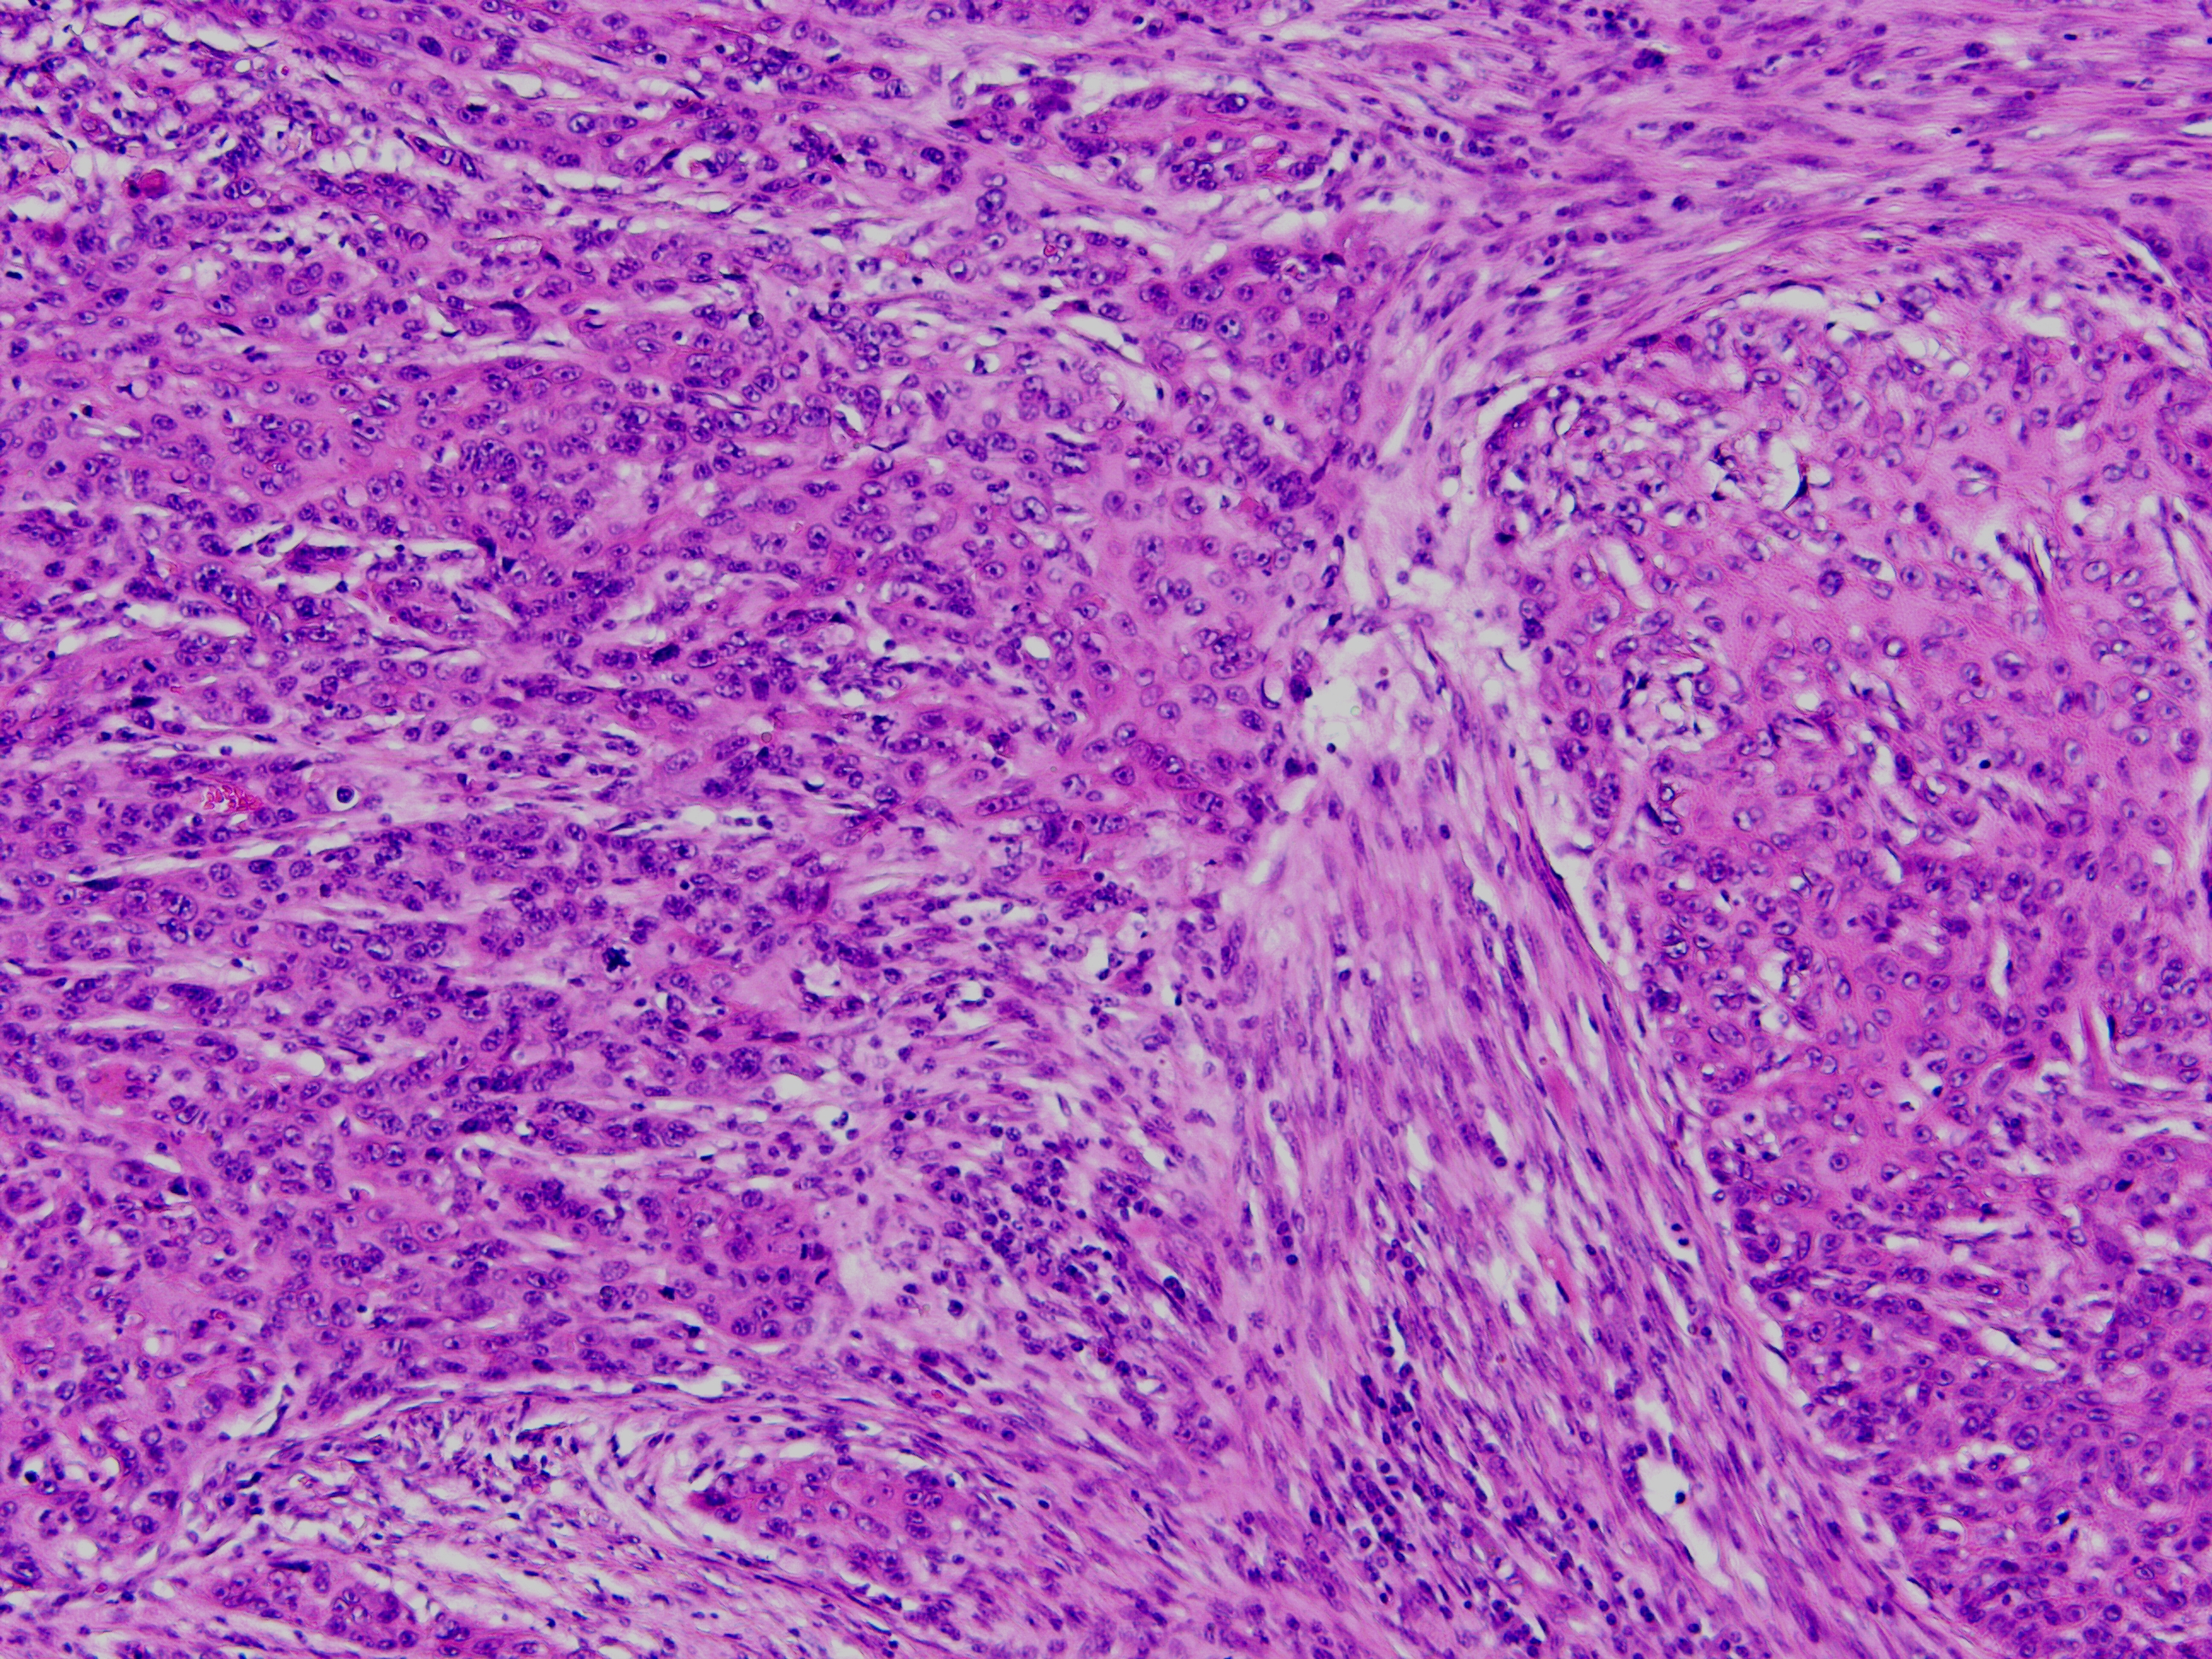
(H&E, 10× objective)
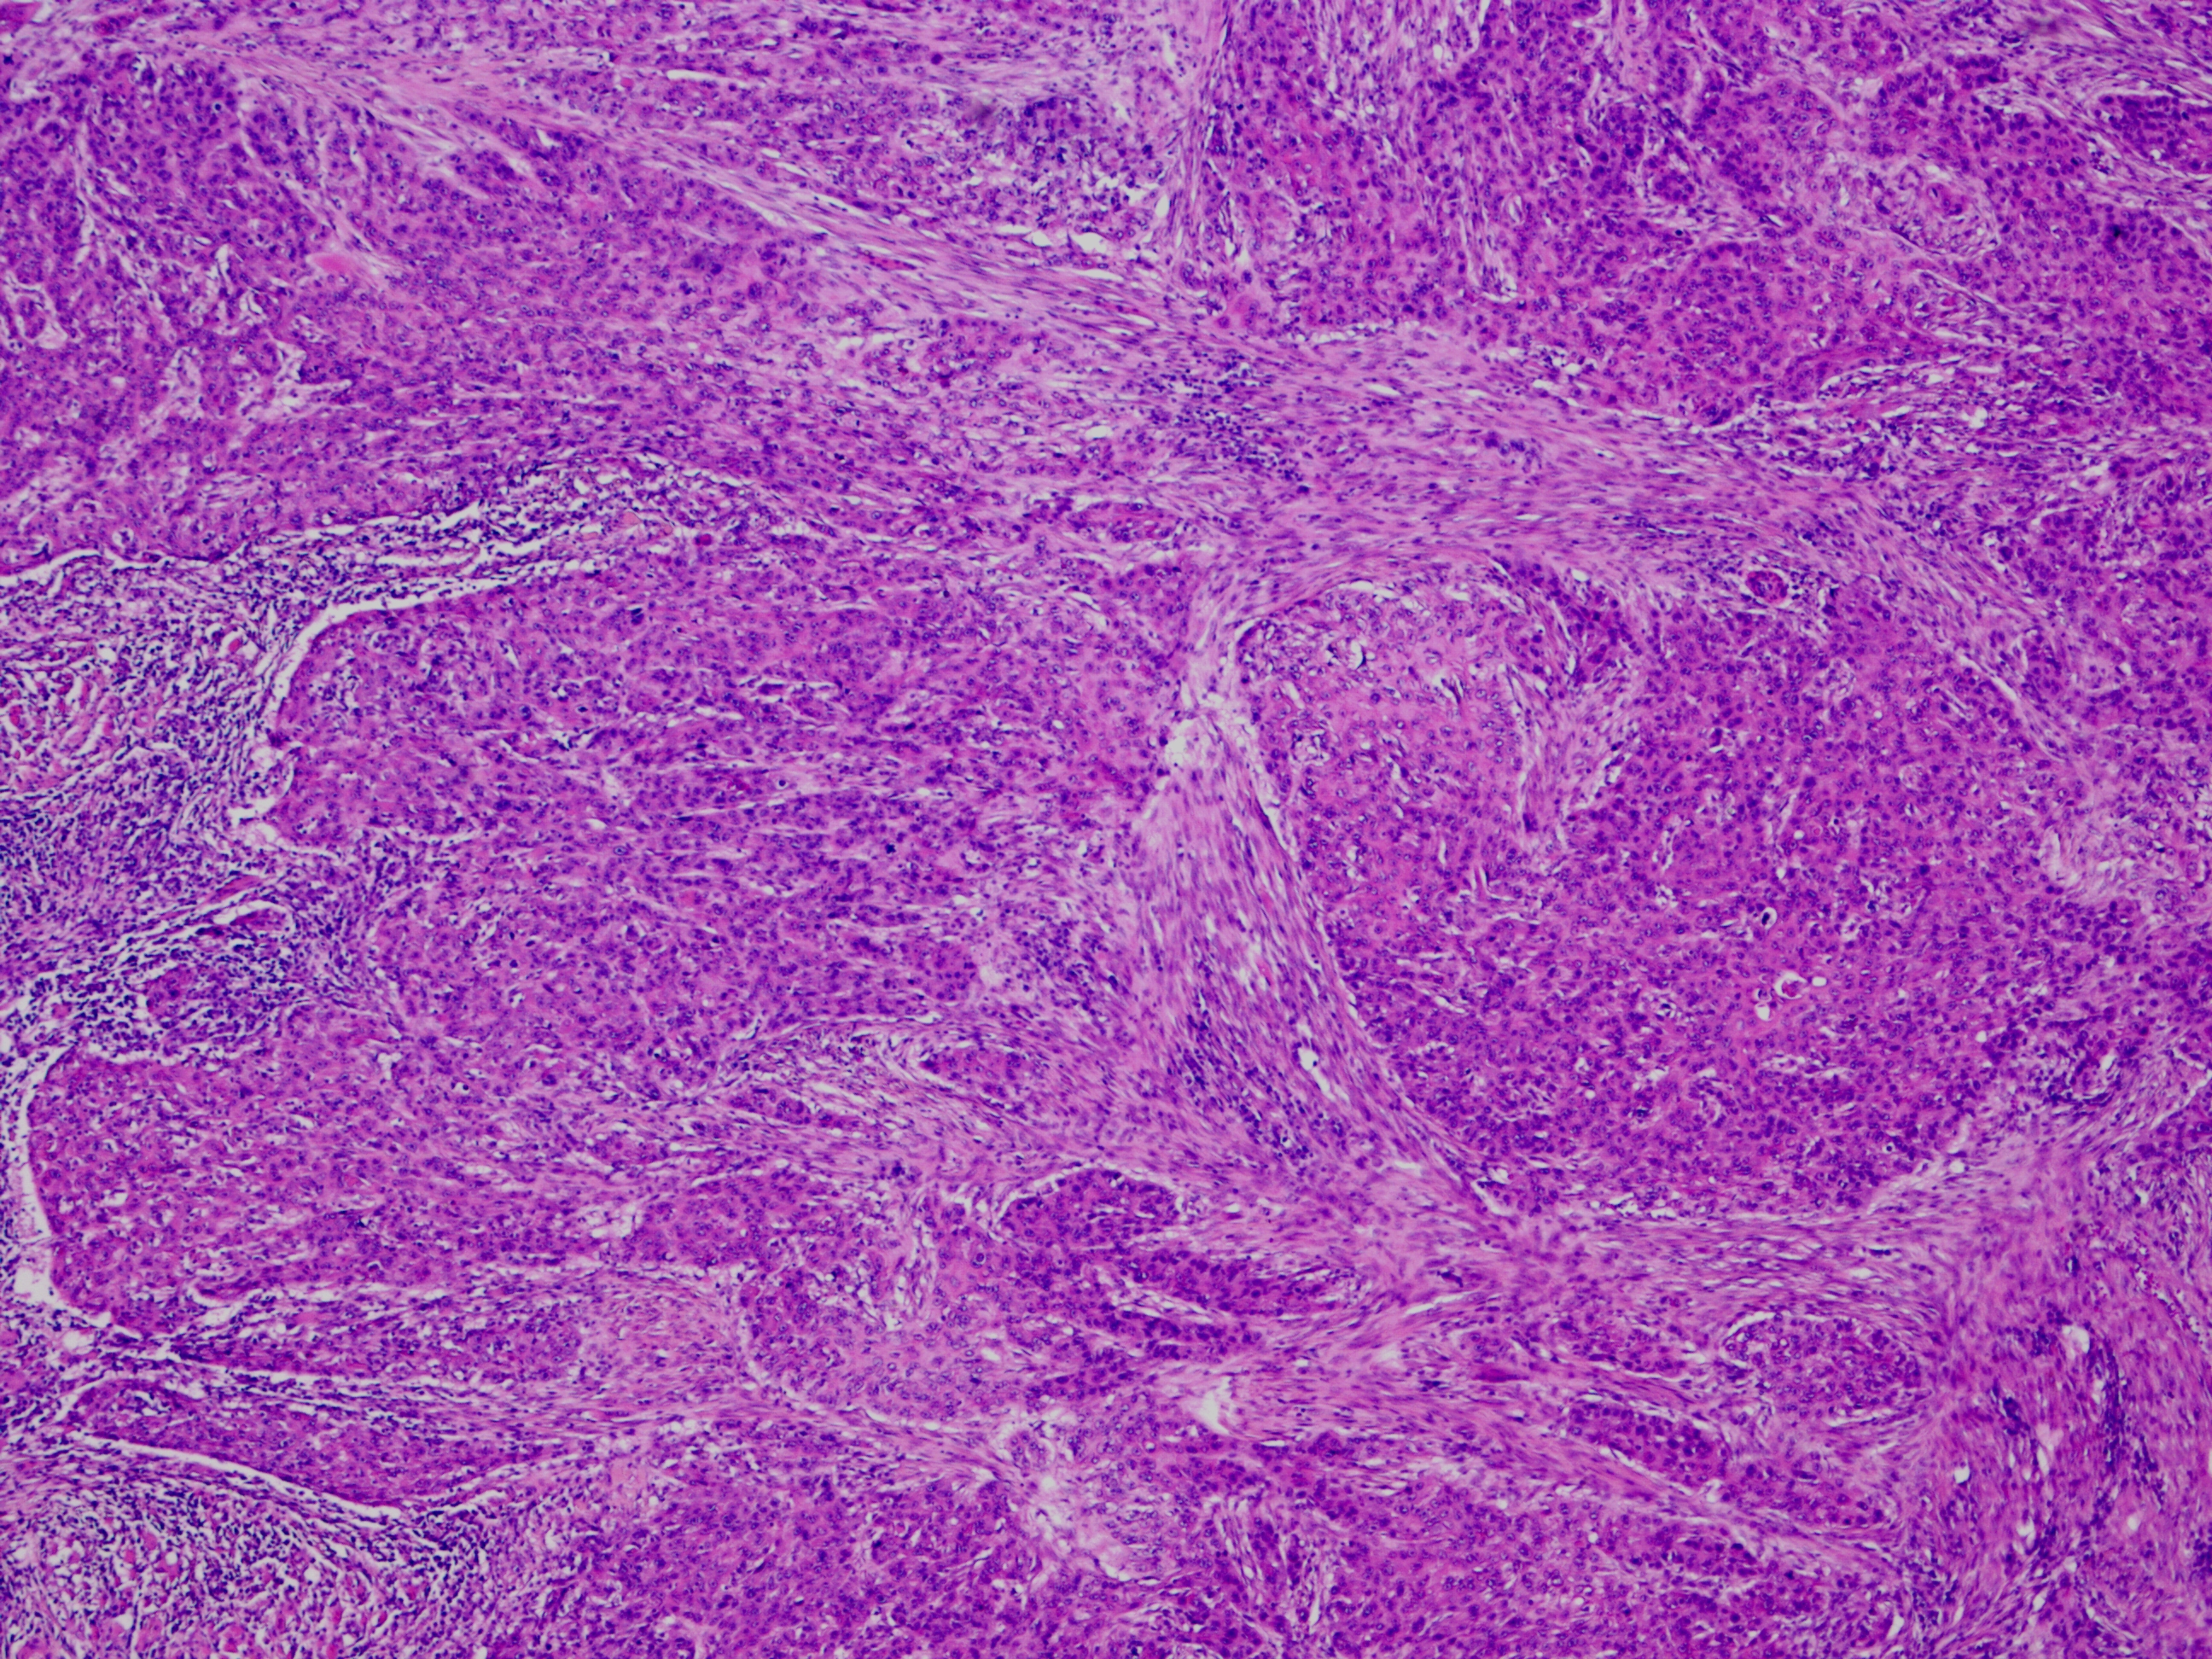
(H&E, 4× objective)
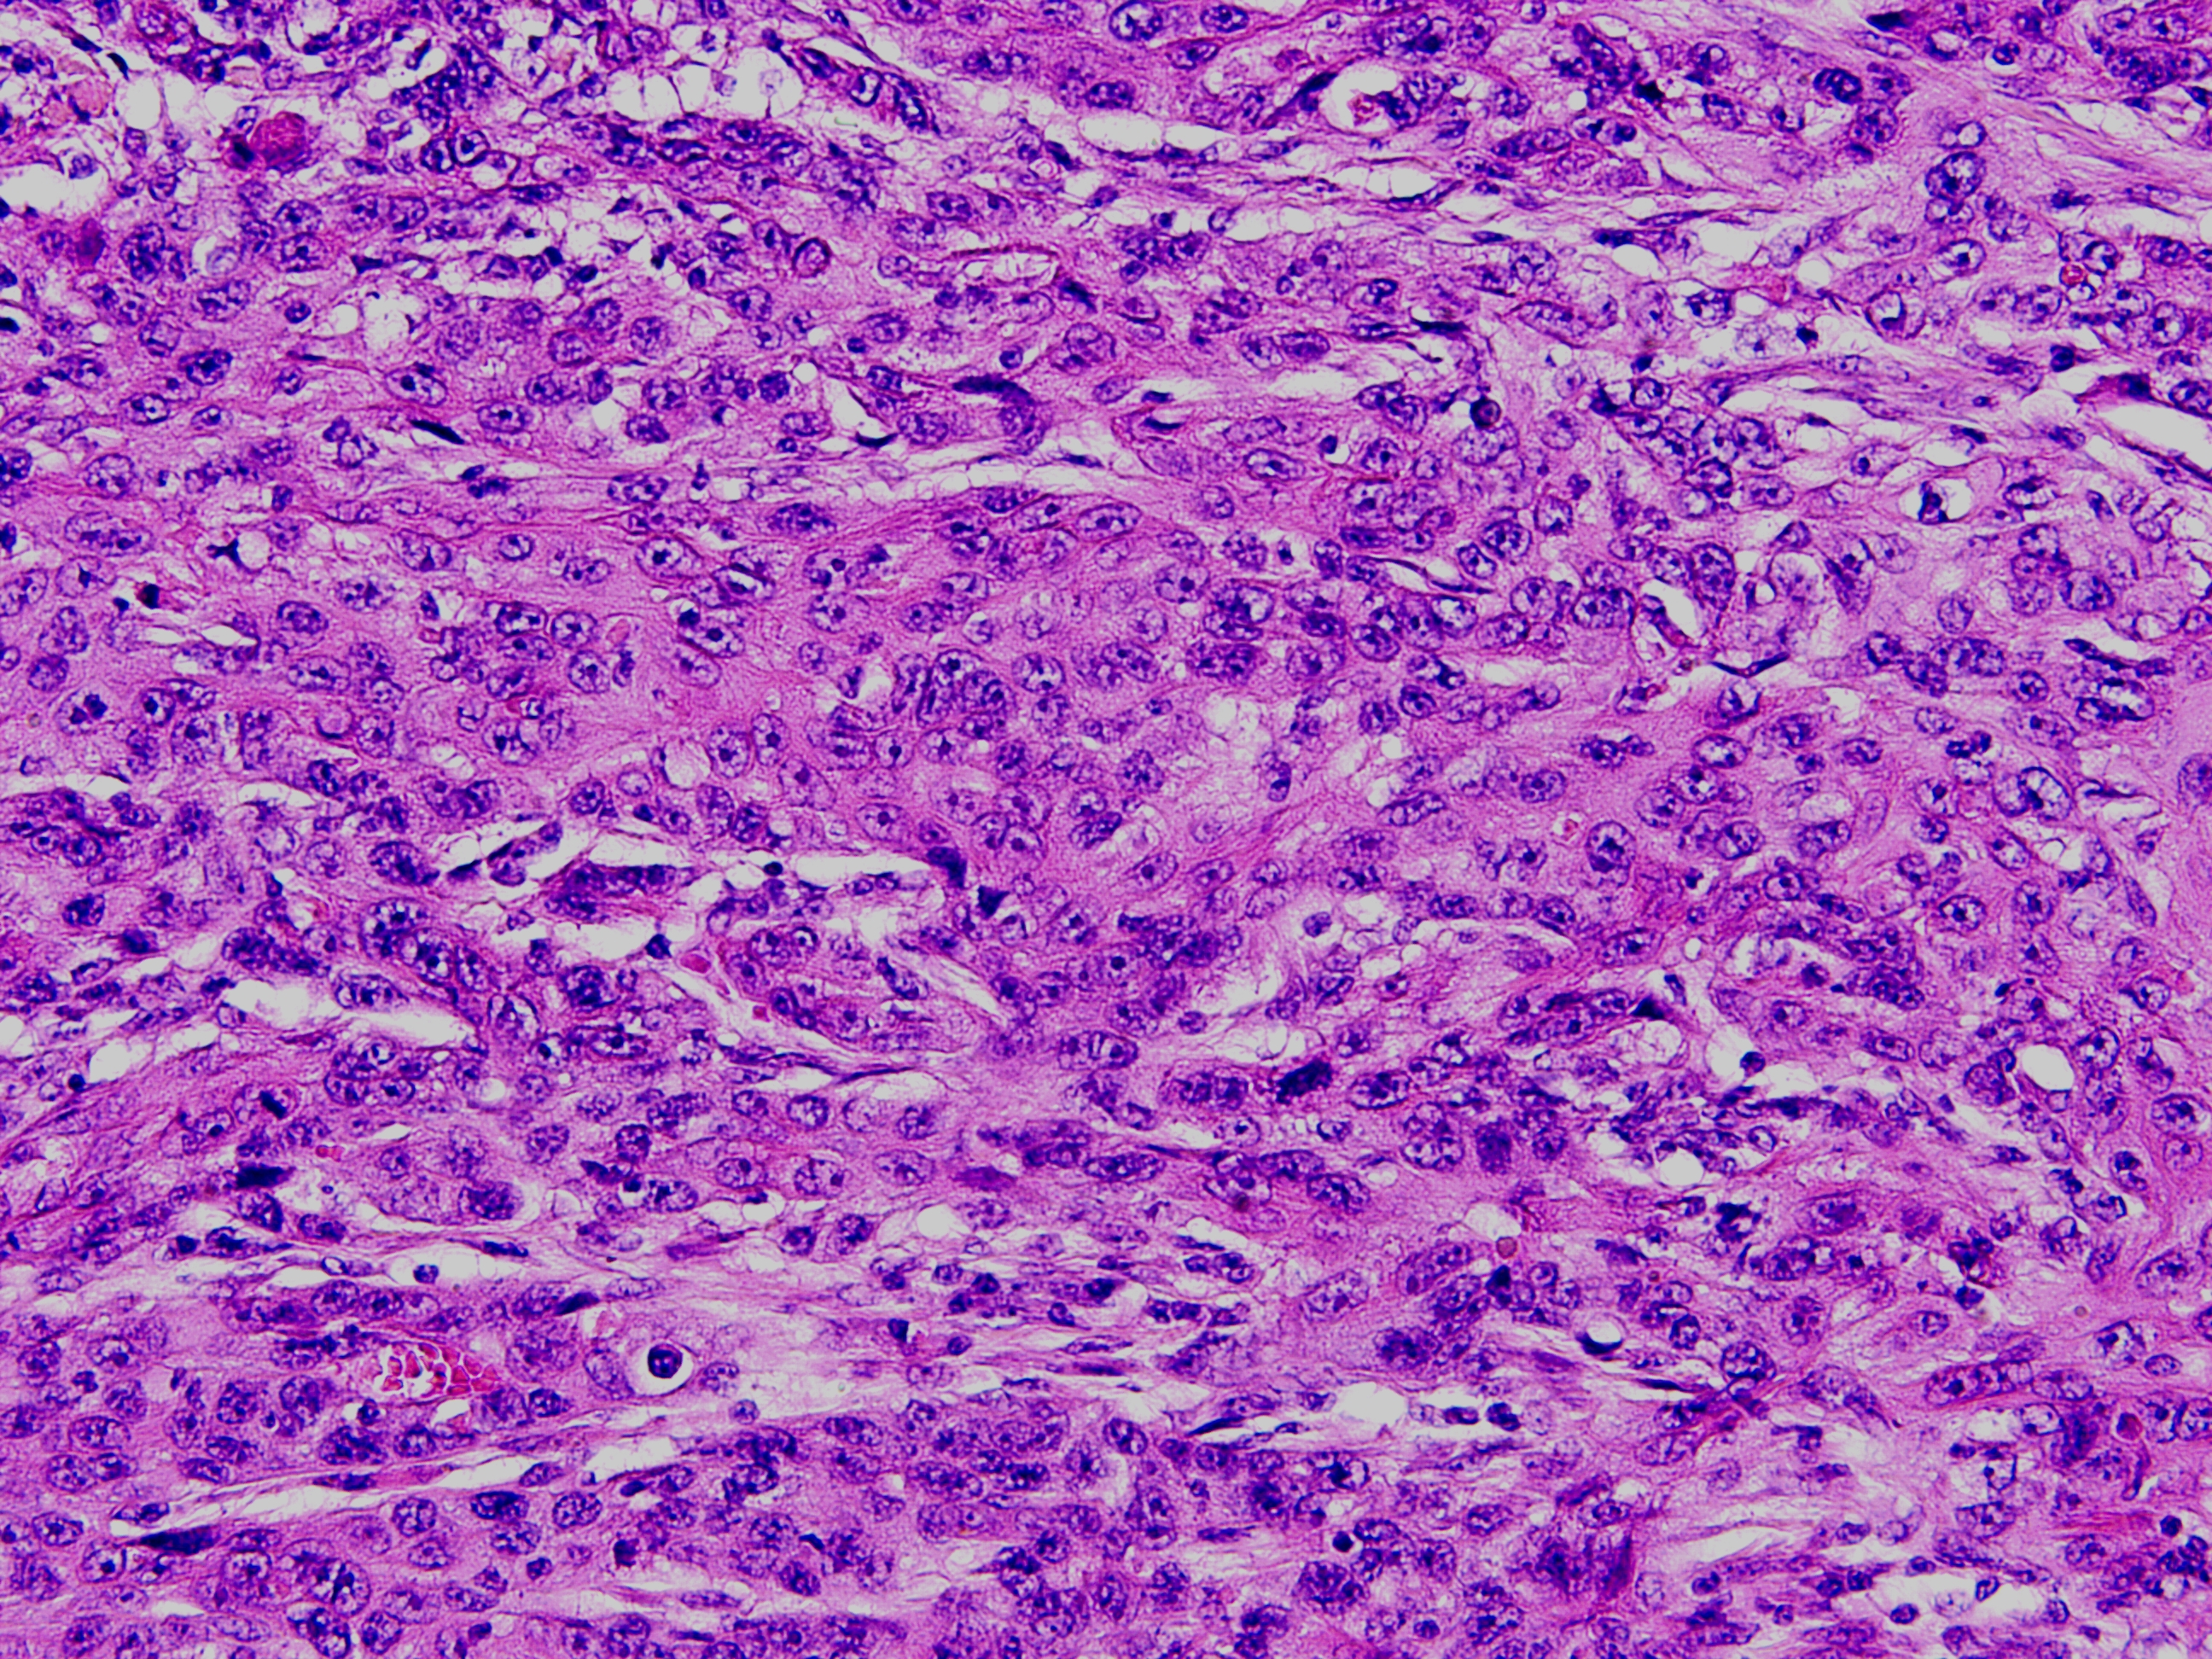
(H&E, 20× objective)
H&E section from the tongue showing the central part of the tumor.
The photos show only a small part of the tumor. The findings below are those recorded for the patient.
The tumor was diagnosed as moderately differentiated squamous cell carcinoma (G2). The patient's record lists lymph node metastasis. There is no record of perineural invasion or intravascular tumor emboli. The resection margin was recorded as clear of tumor.